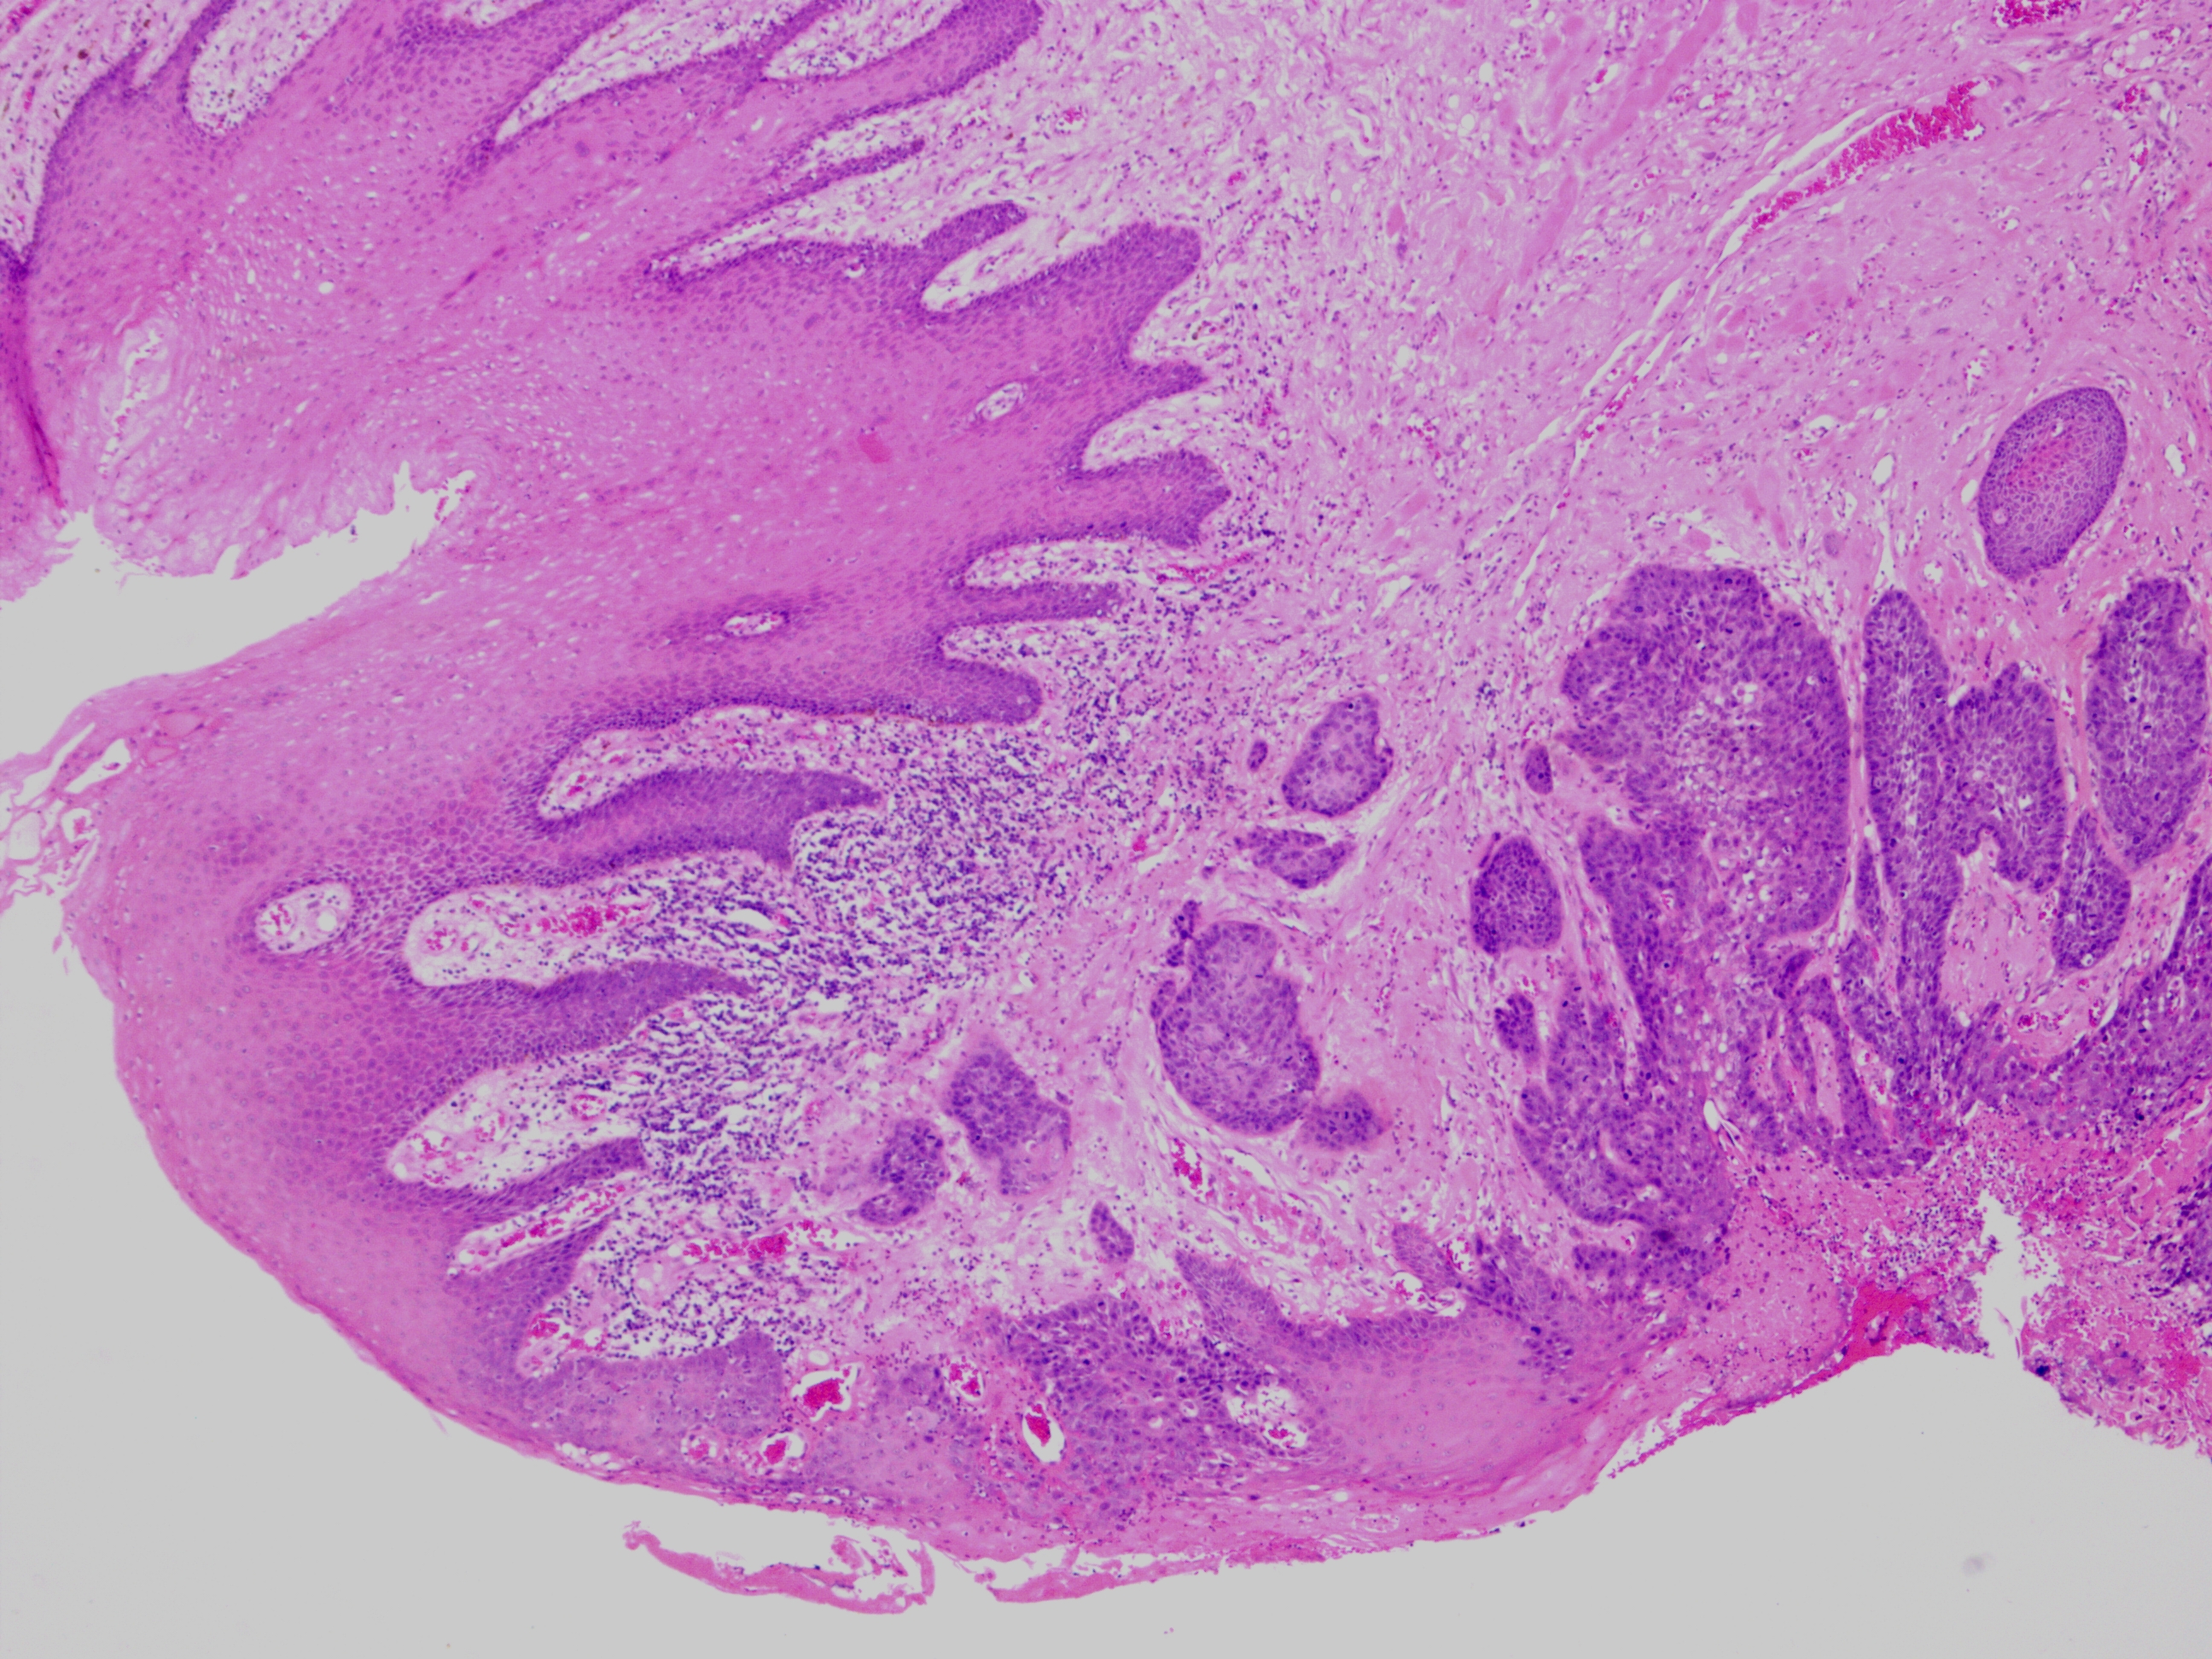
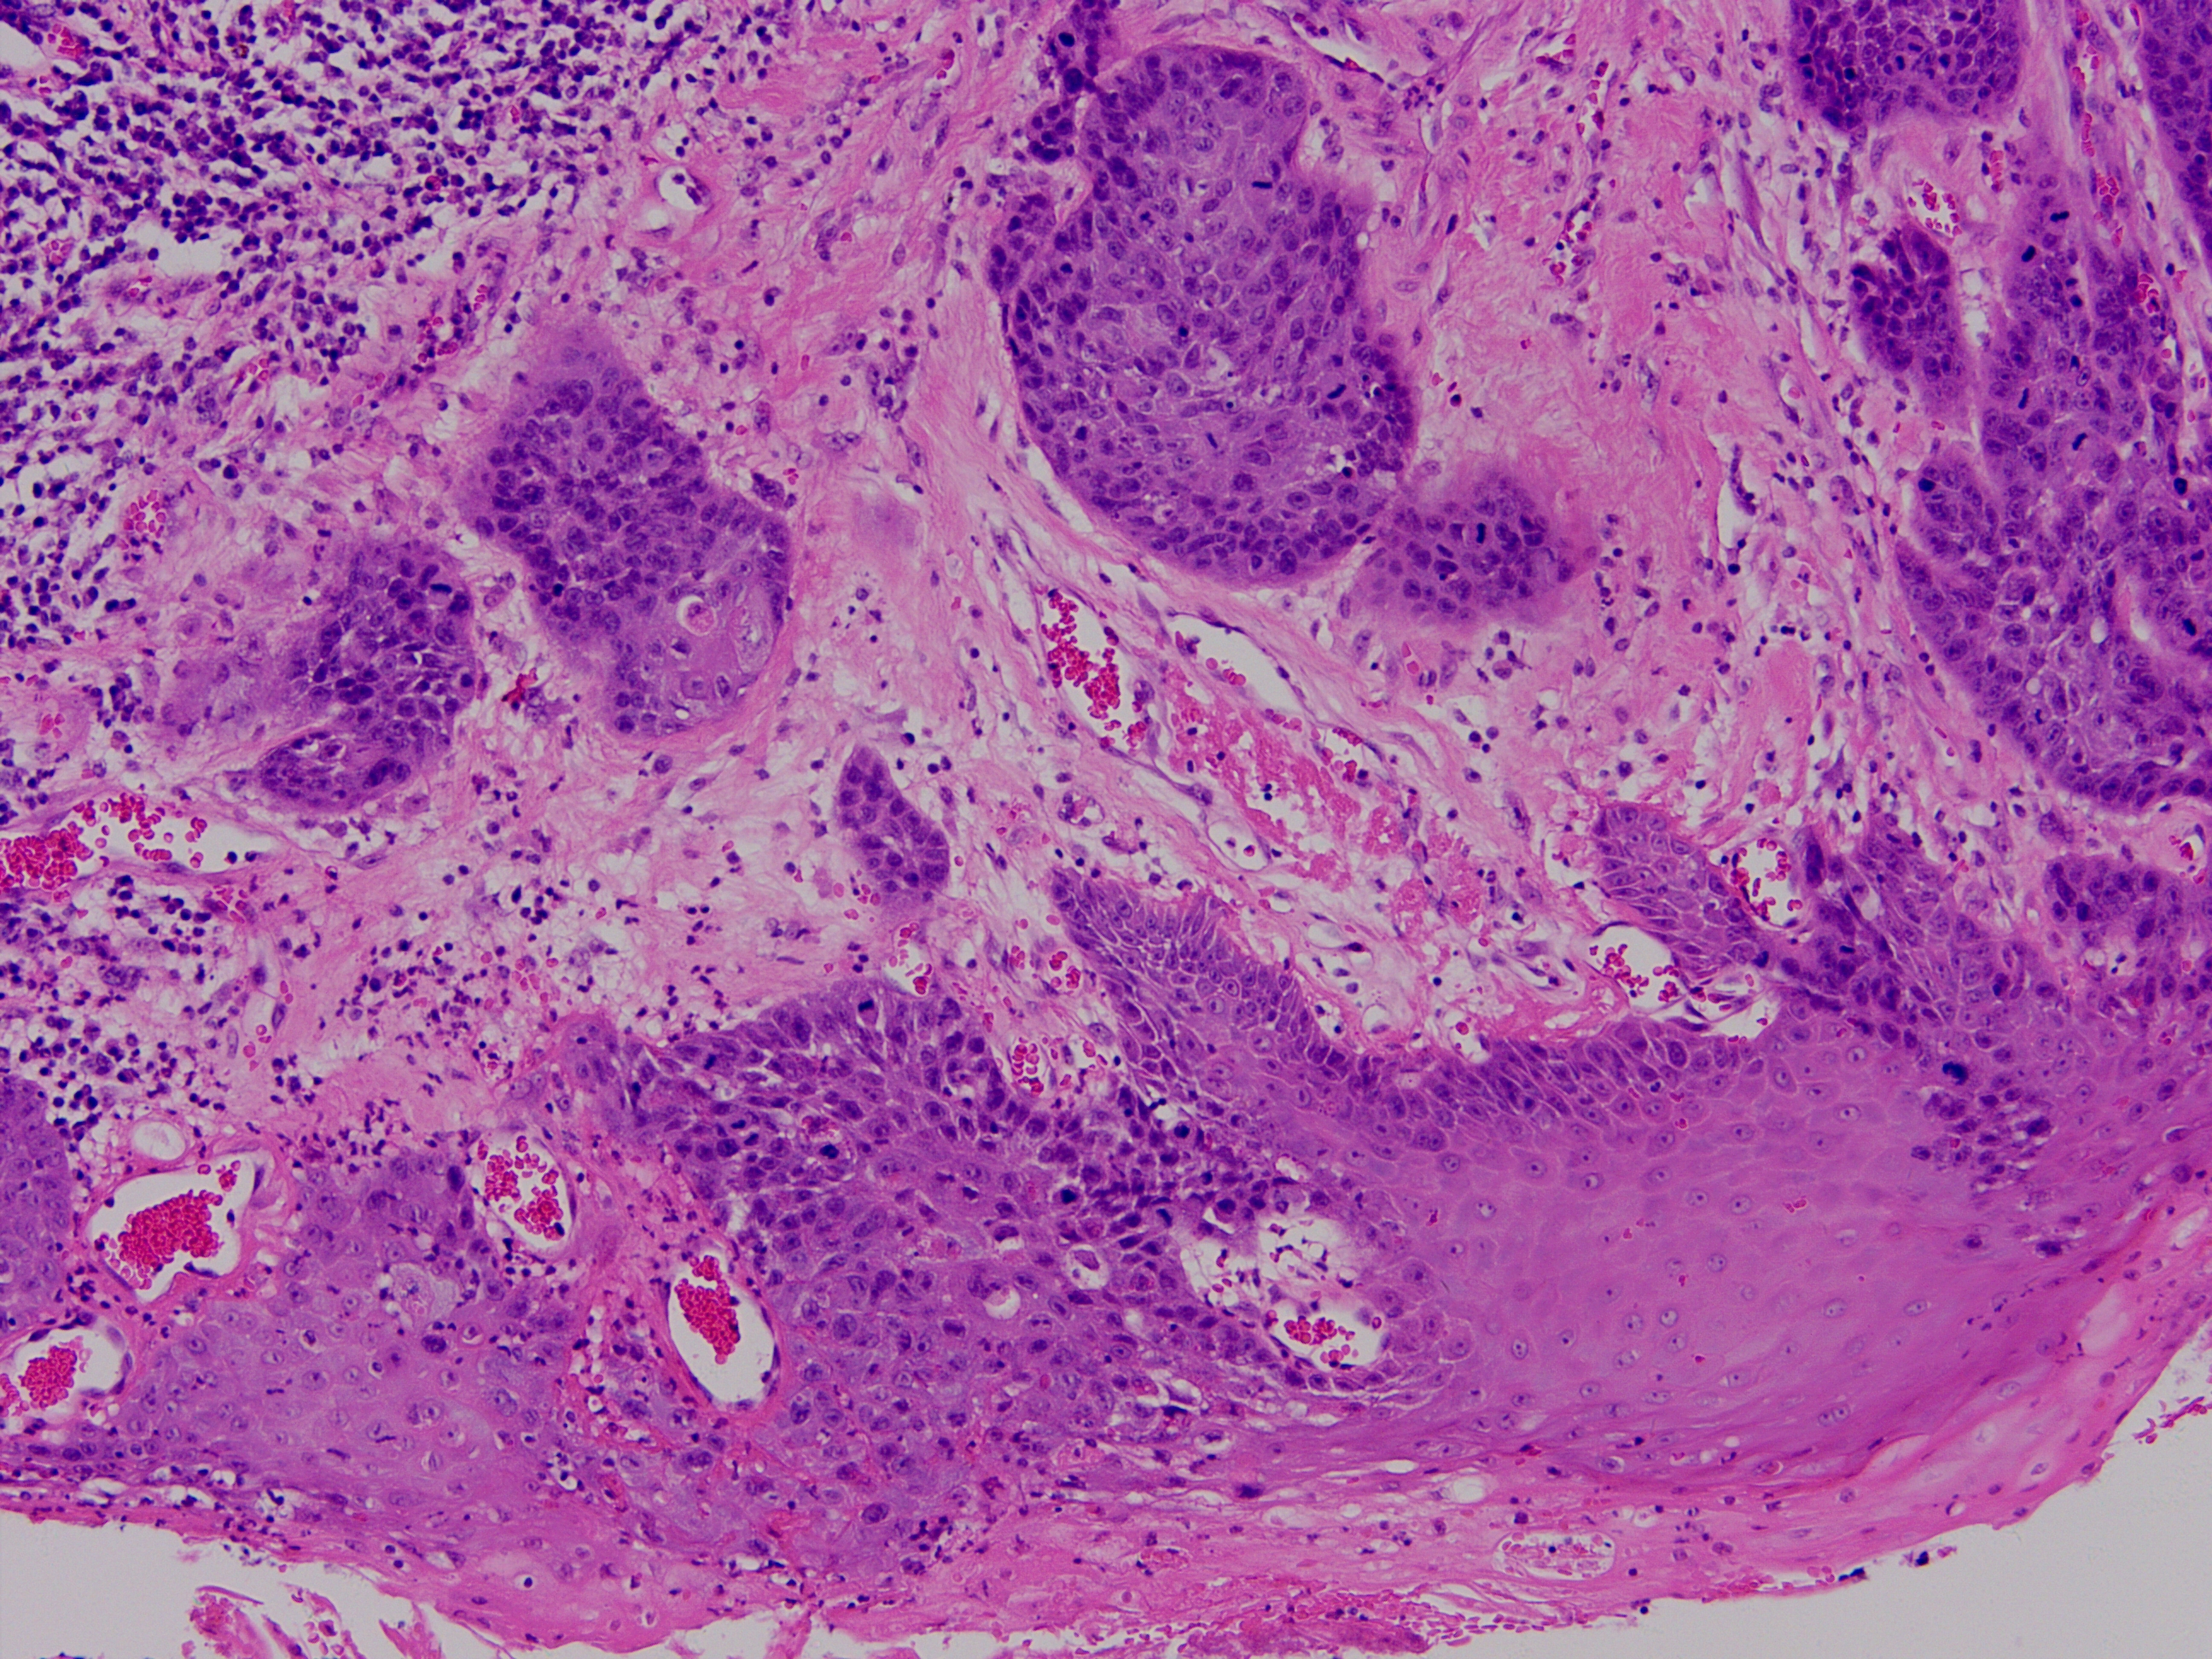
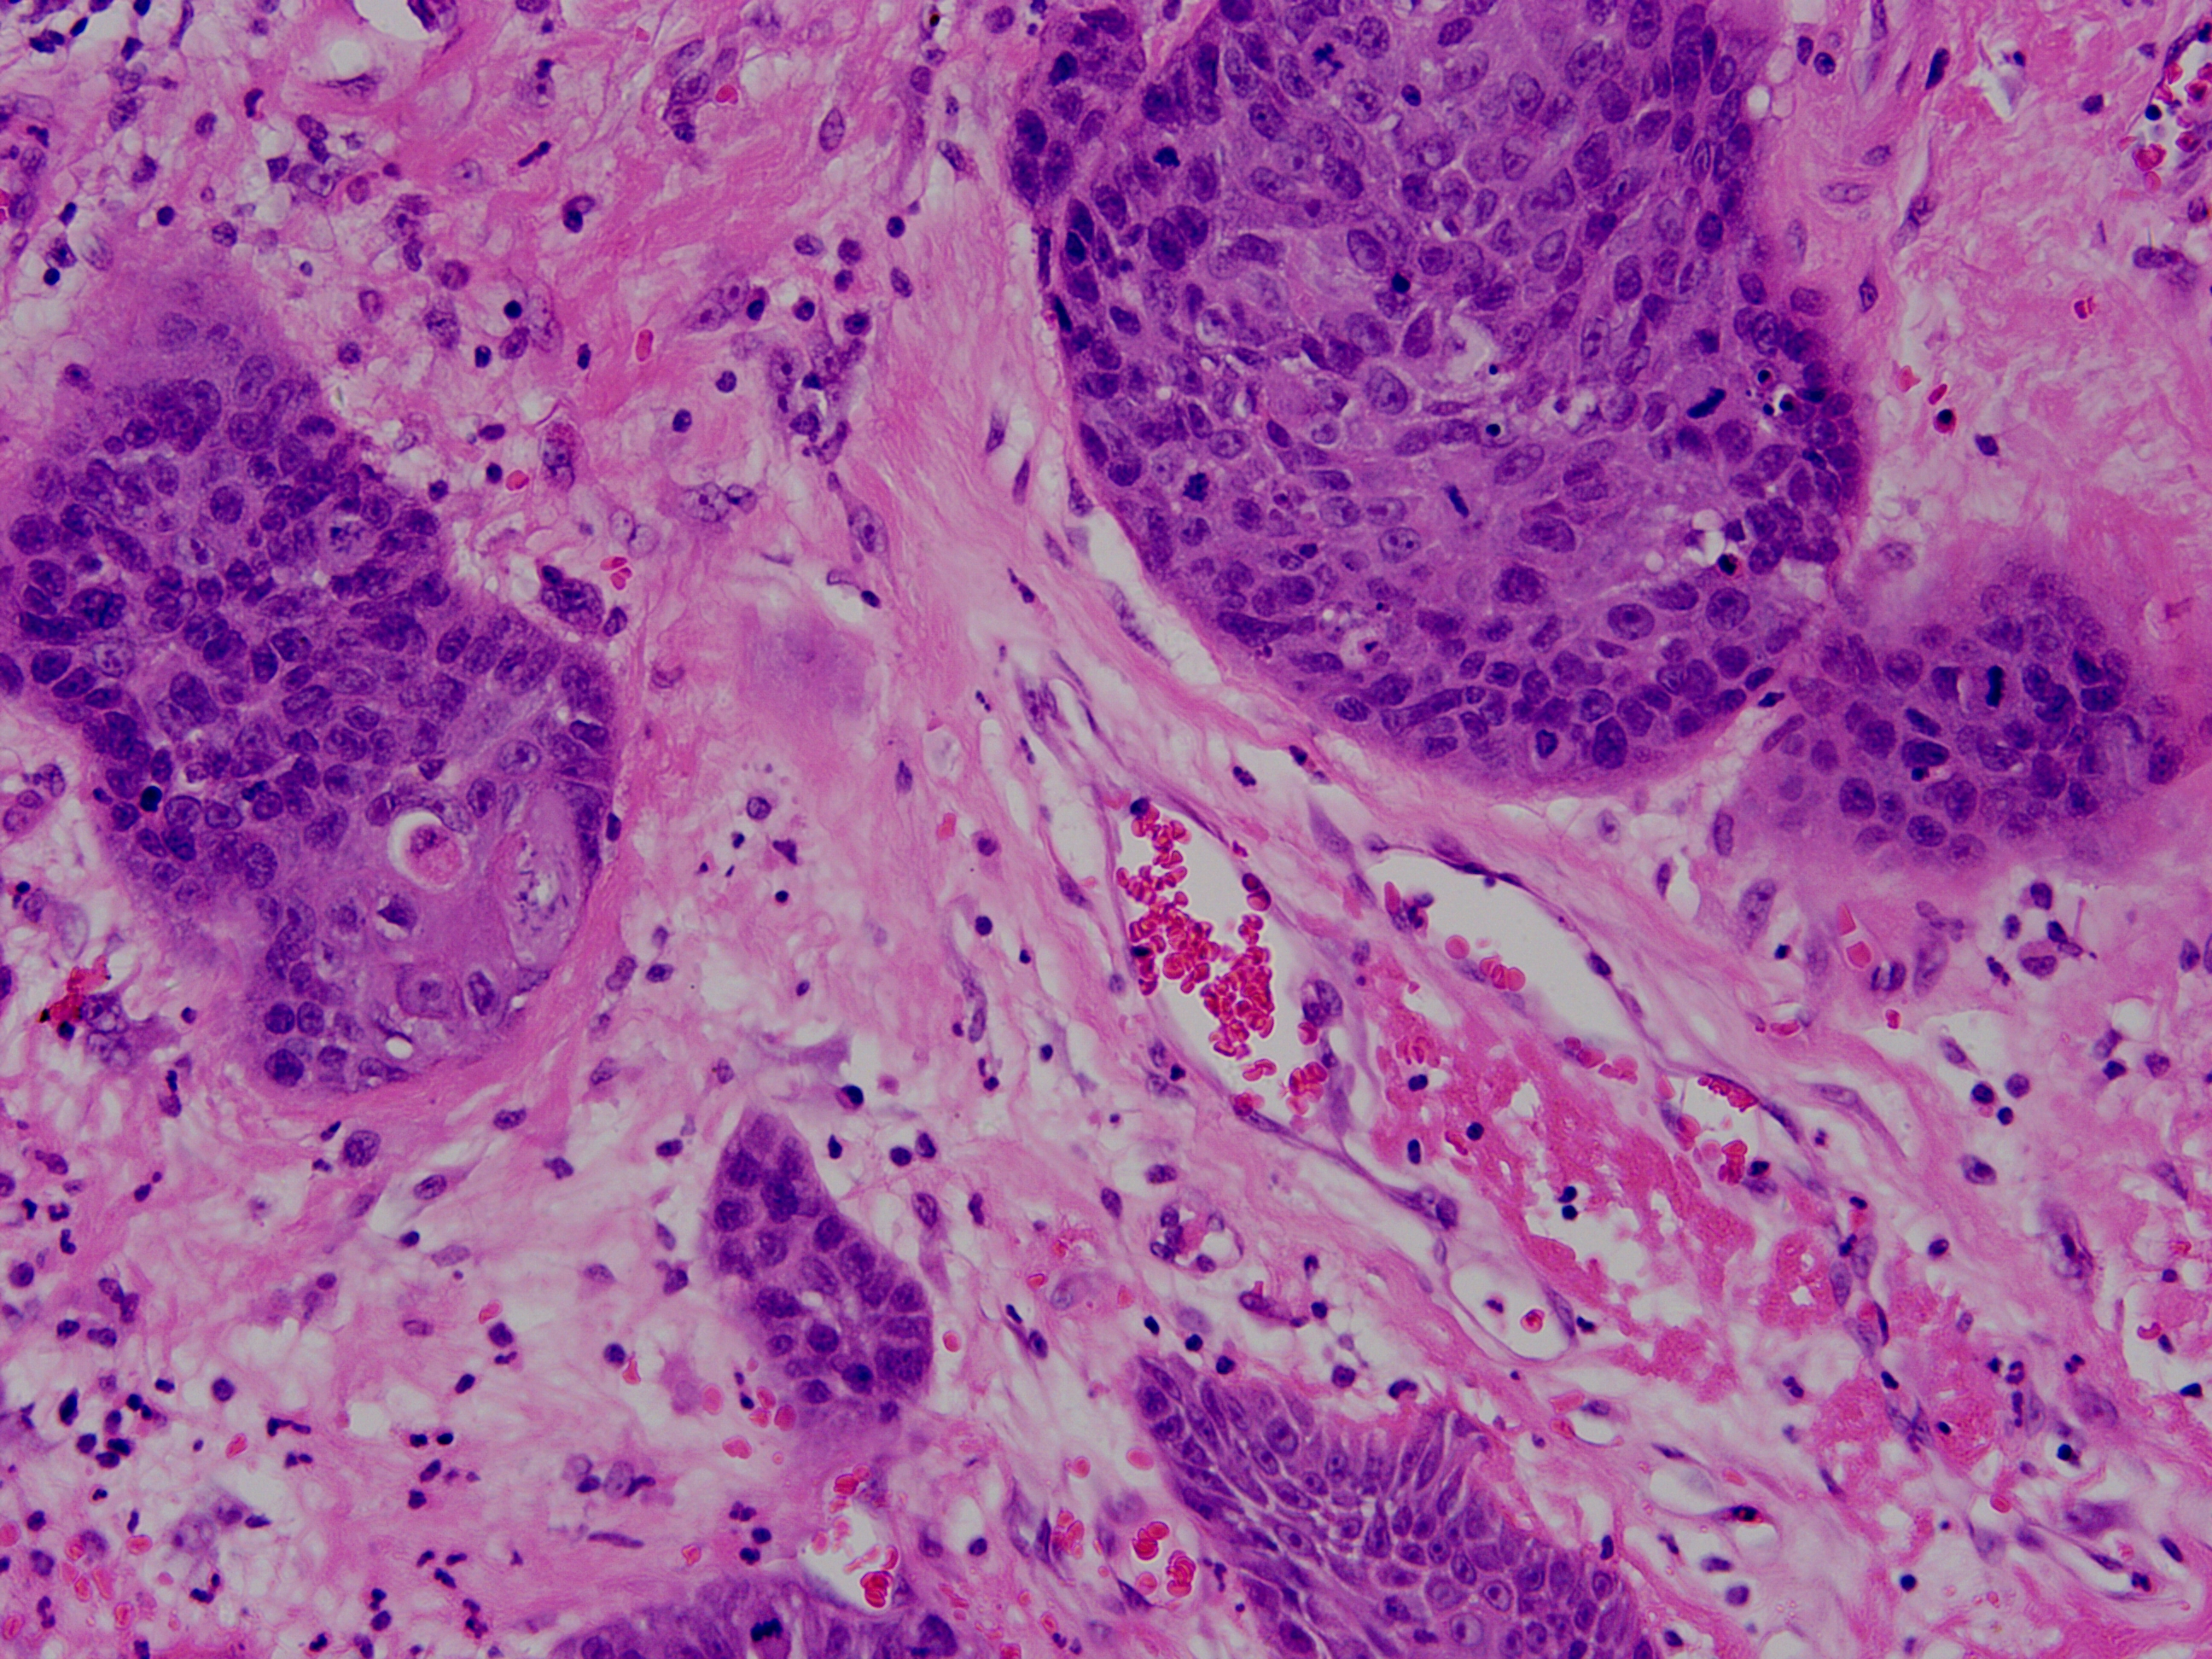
H&E section from the oropharynx or palate showing the tumor at original magnifications of x40, x100 and x200, in that order.
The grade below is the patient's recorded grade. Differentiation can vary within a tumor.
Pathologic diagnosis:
Moderately differentiated squamous cell carcinoma.